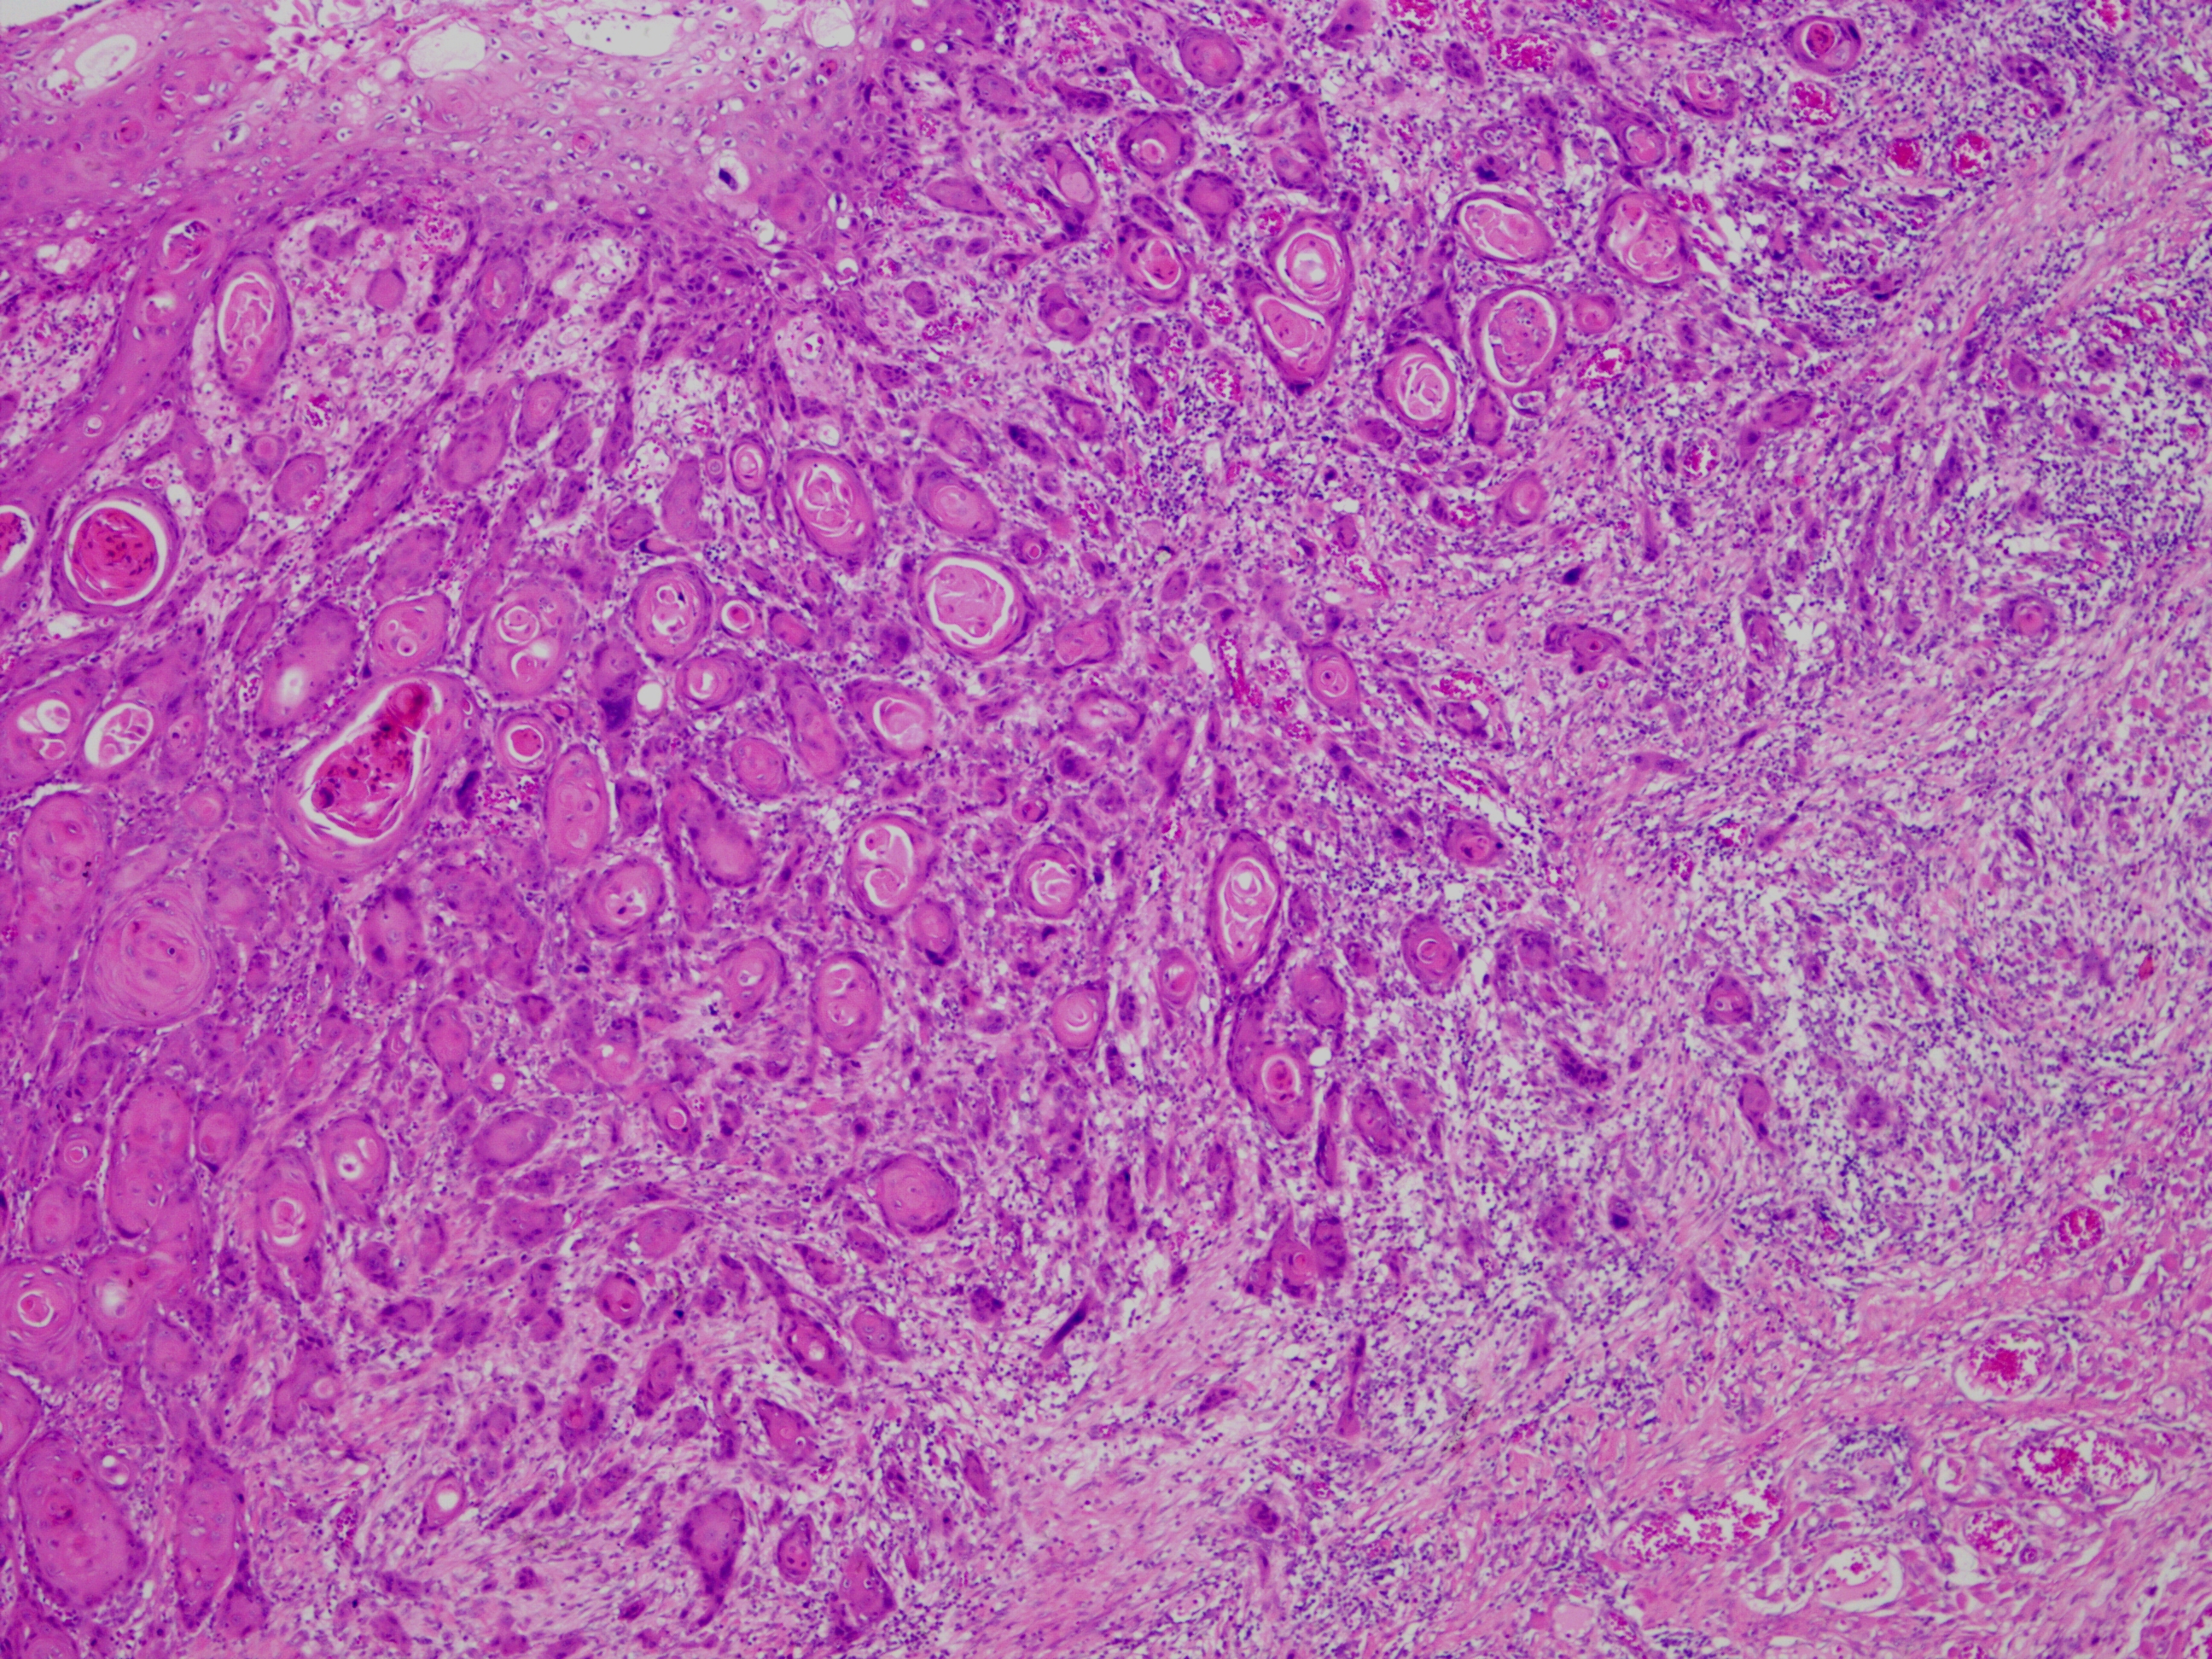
(H&E, original magnification ×40)
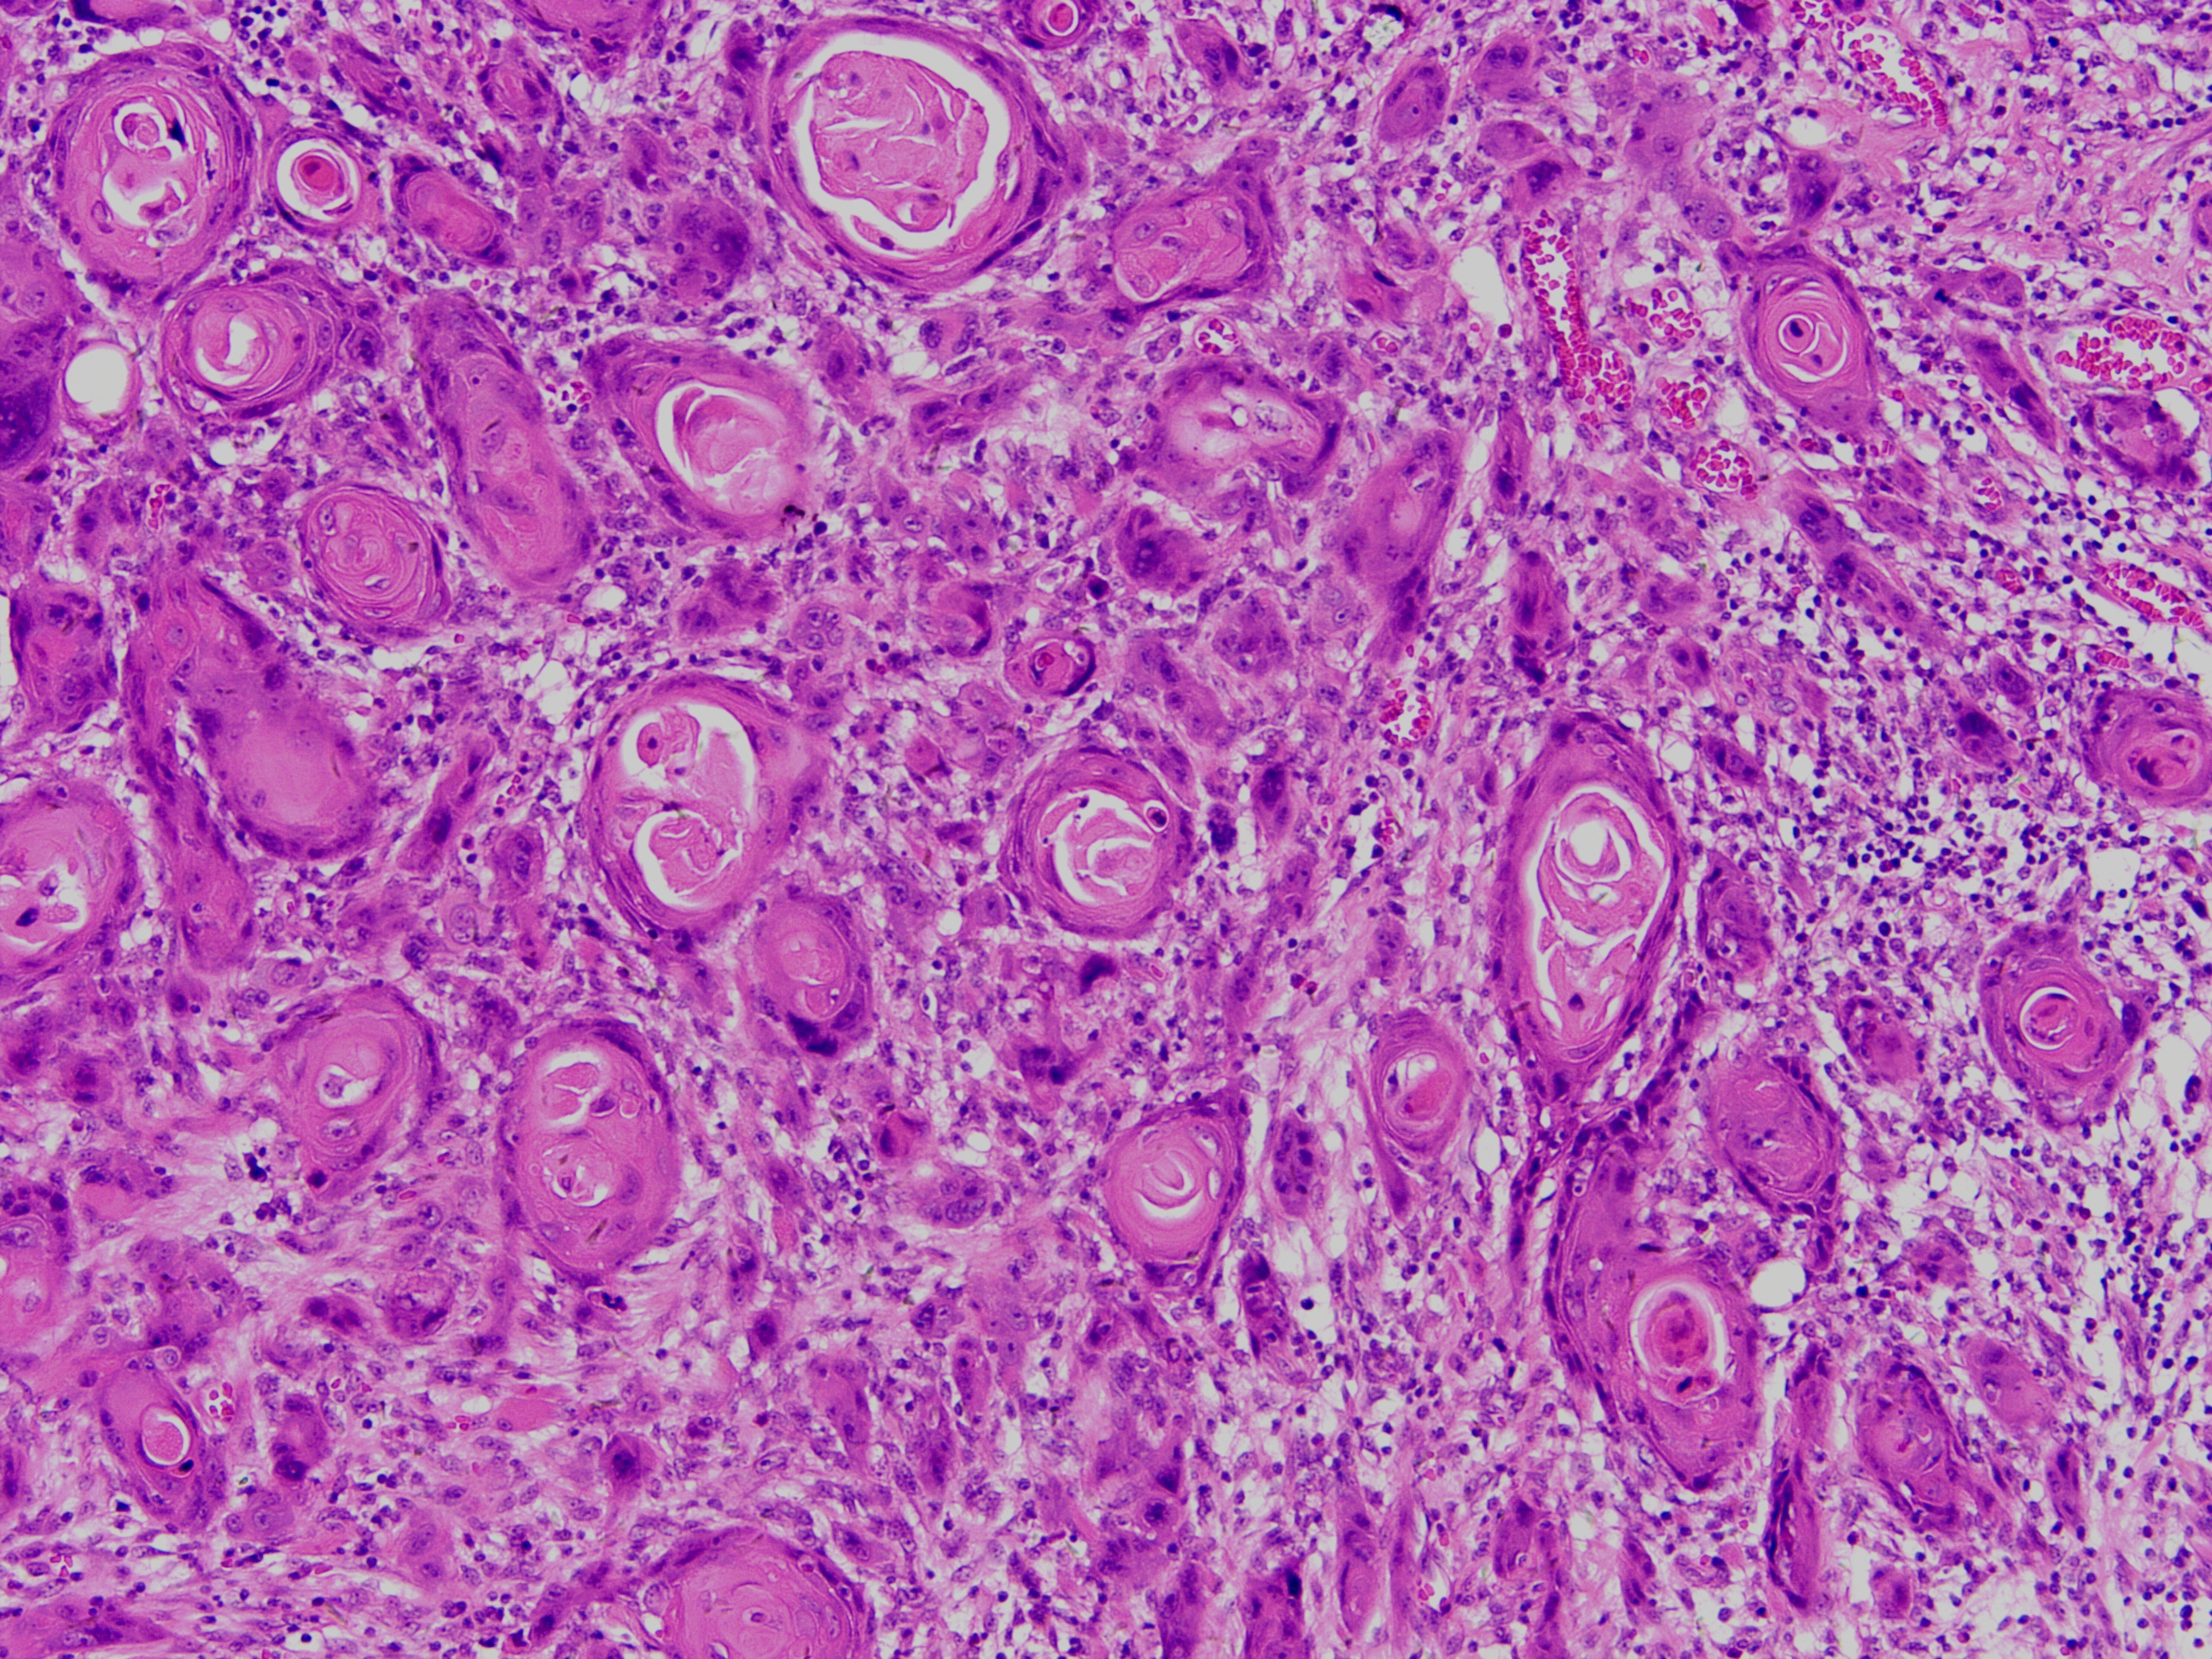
(H&E, original magnification ×100)
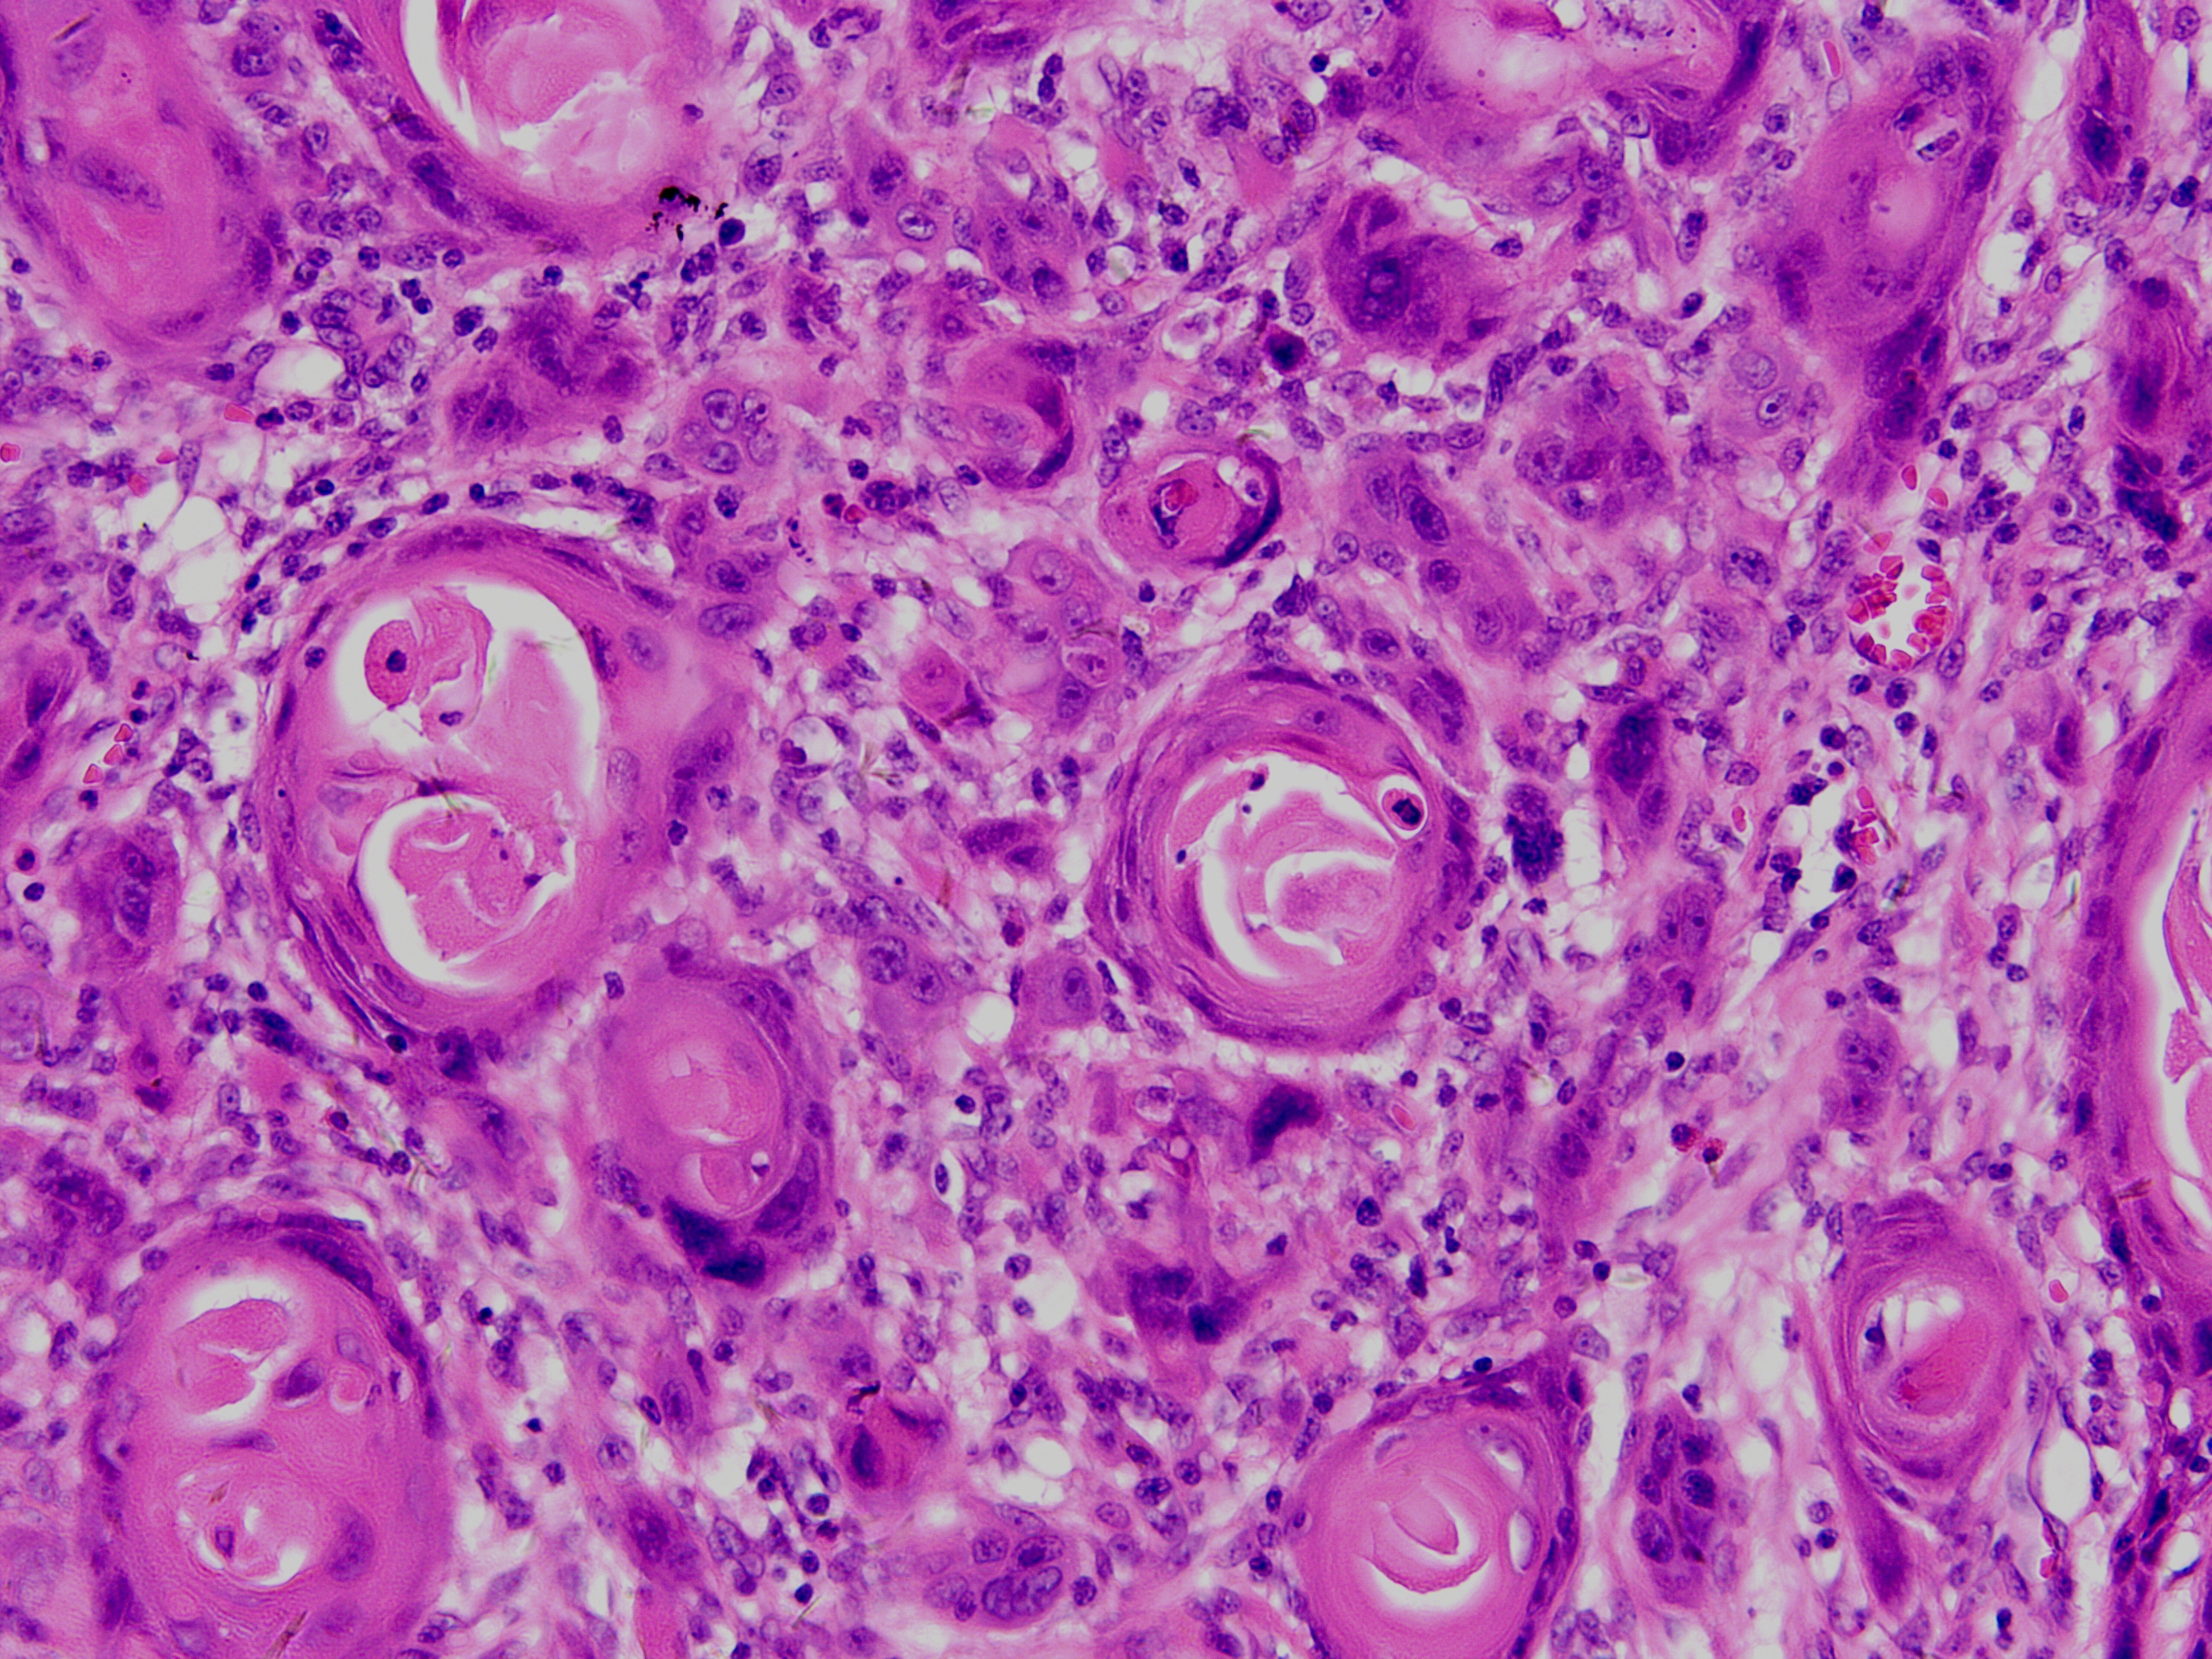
(H&E, original magnification ×200)
Paraffin section from the inner cheek, H&E: three microscope photos from the tumor core.
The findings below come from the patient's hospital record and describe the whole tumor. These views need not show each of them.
The patient's tumor was reported as well differentiated squamous cell carcinoma of the buccal mucosa. Recorded findings include metastasis to head and neck lymph nodes. There is no record of perineural invasion or vascular invasion. The surgical margin was negative.